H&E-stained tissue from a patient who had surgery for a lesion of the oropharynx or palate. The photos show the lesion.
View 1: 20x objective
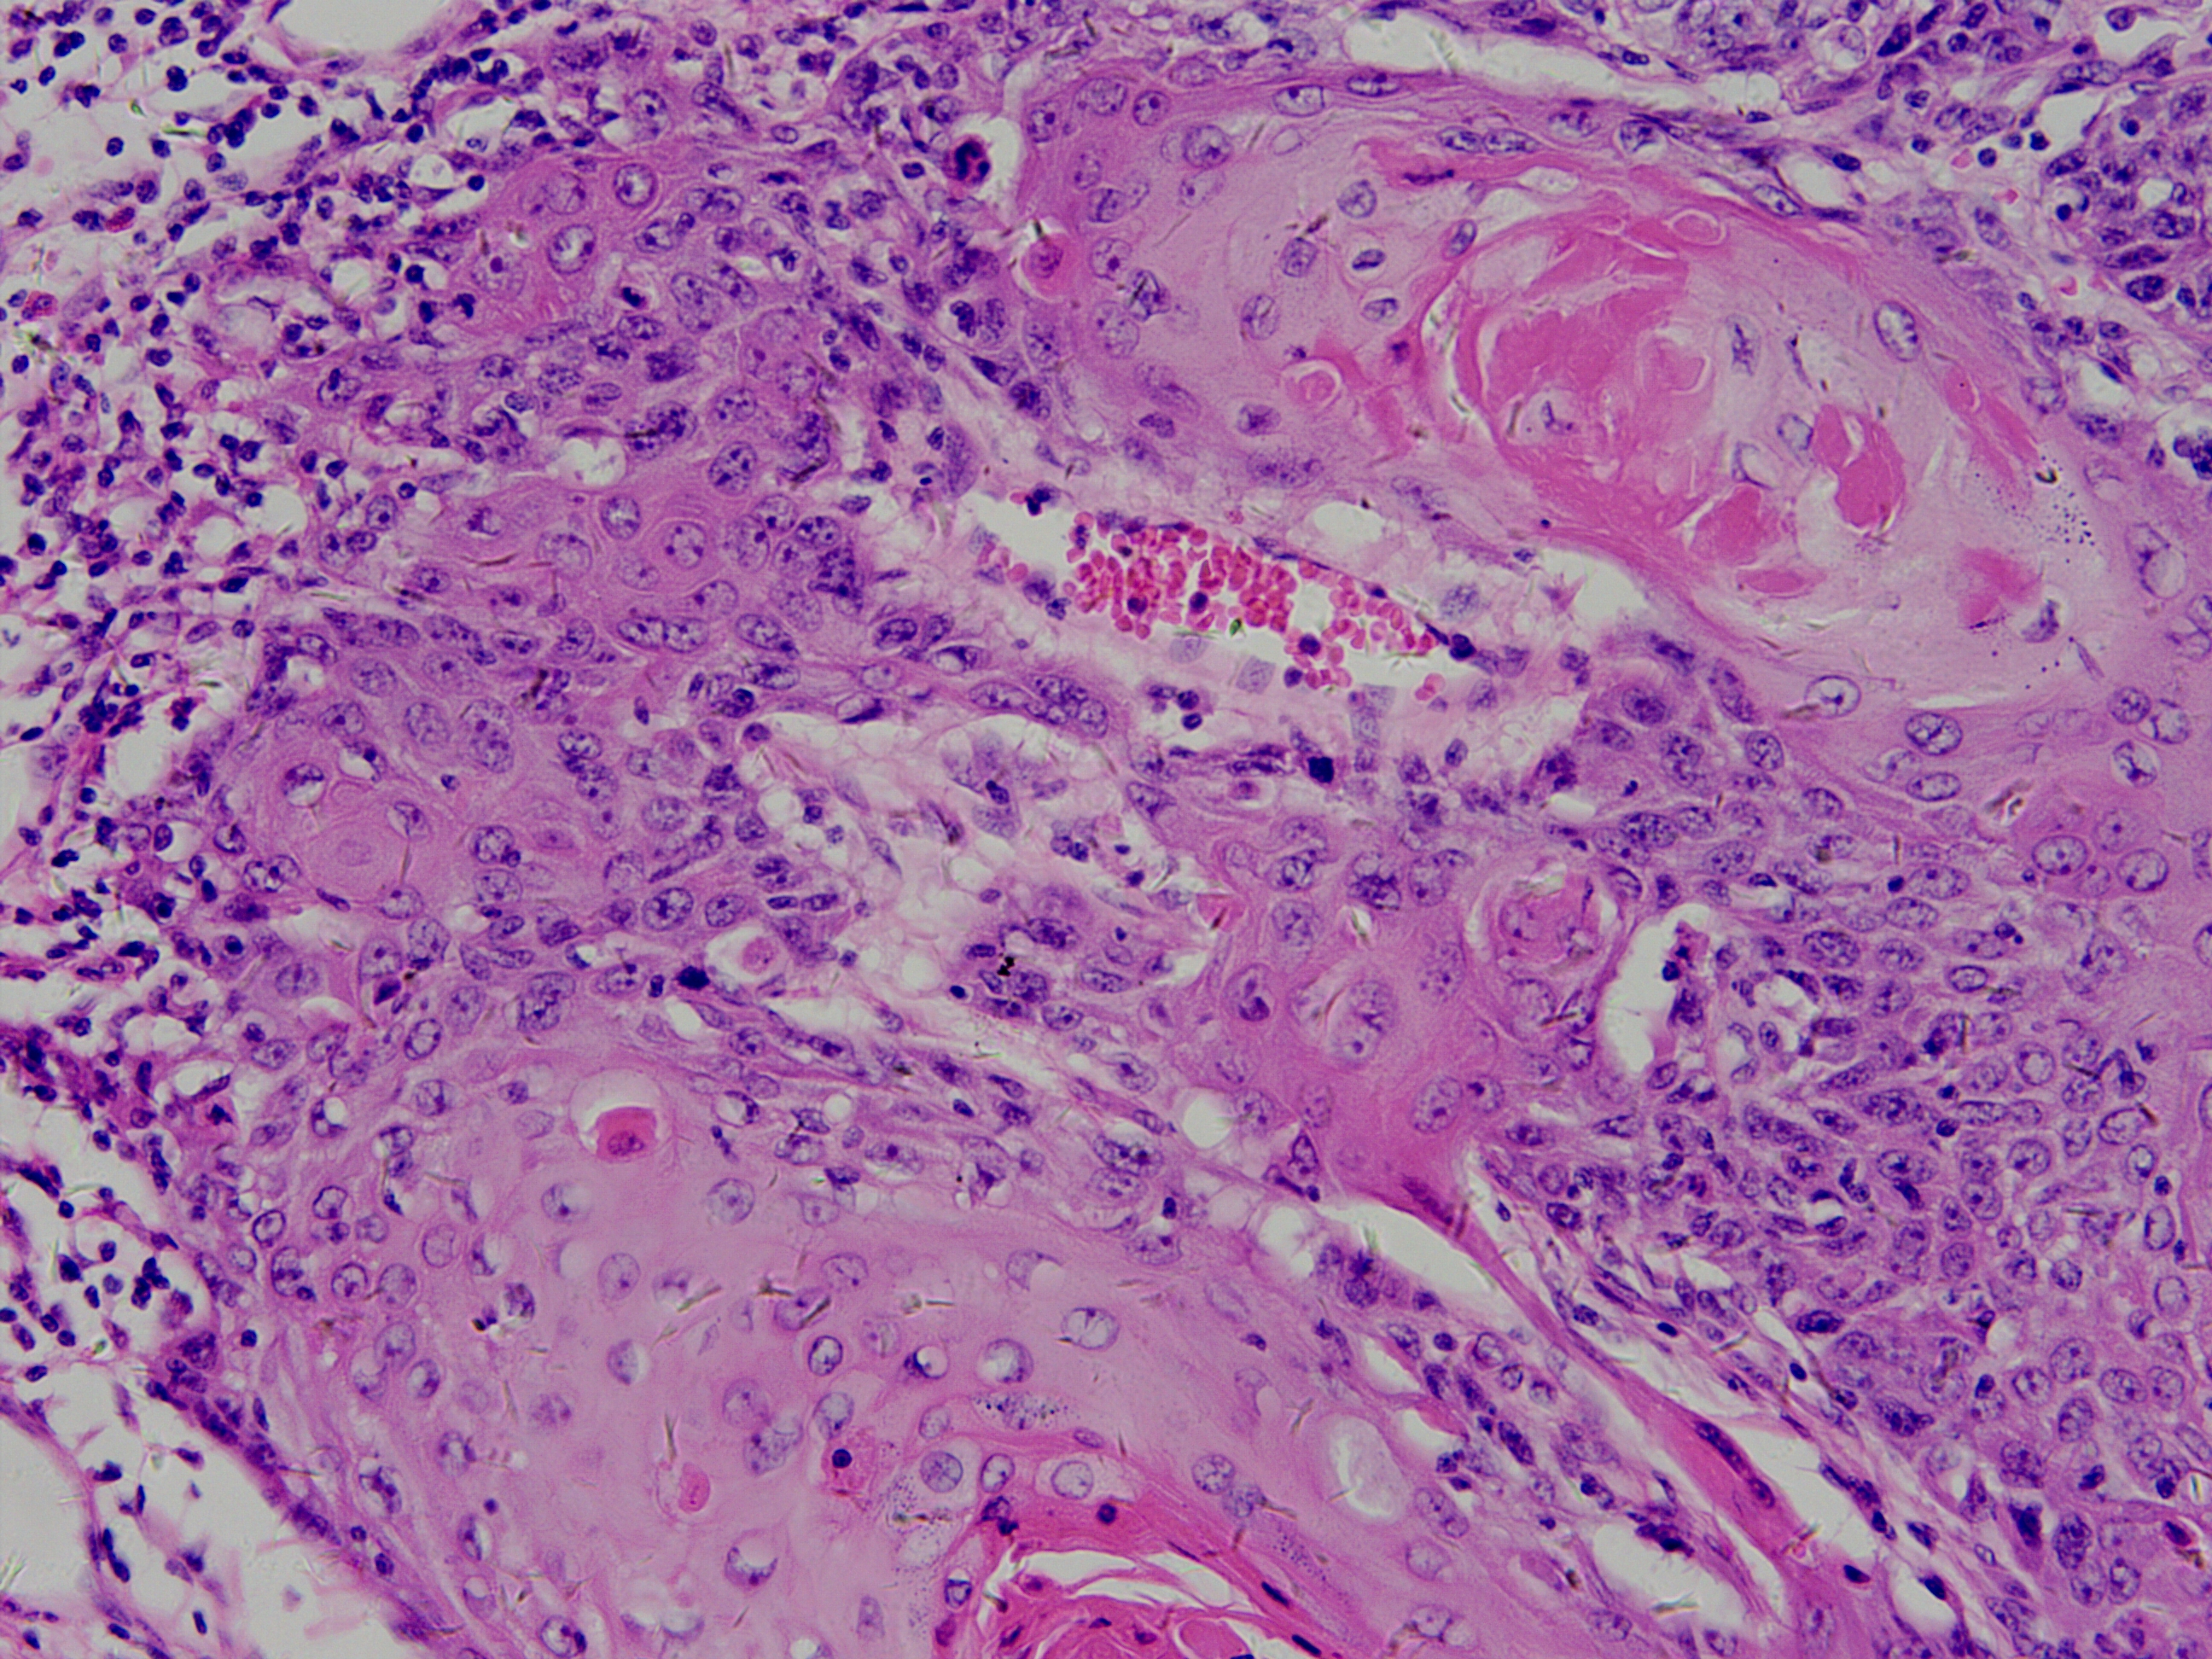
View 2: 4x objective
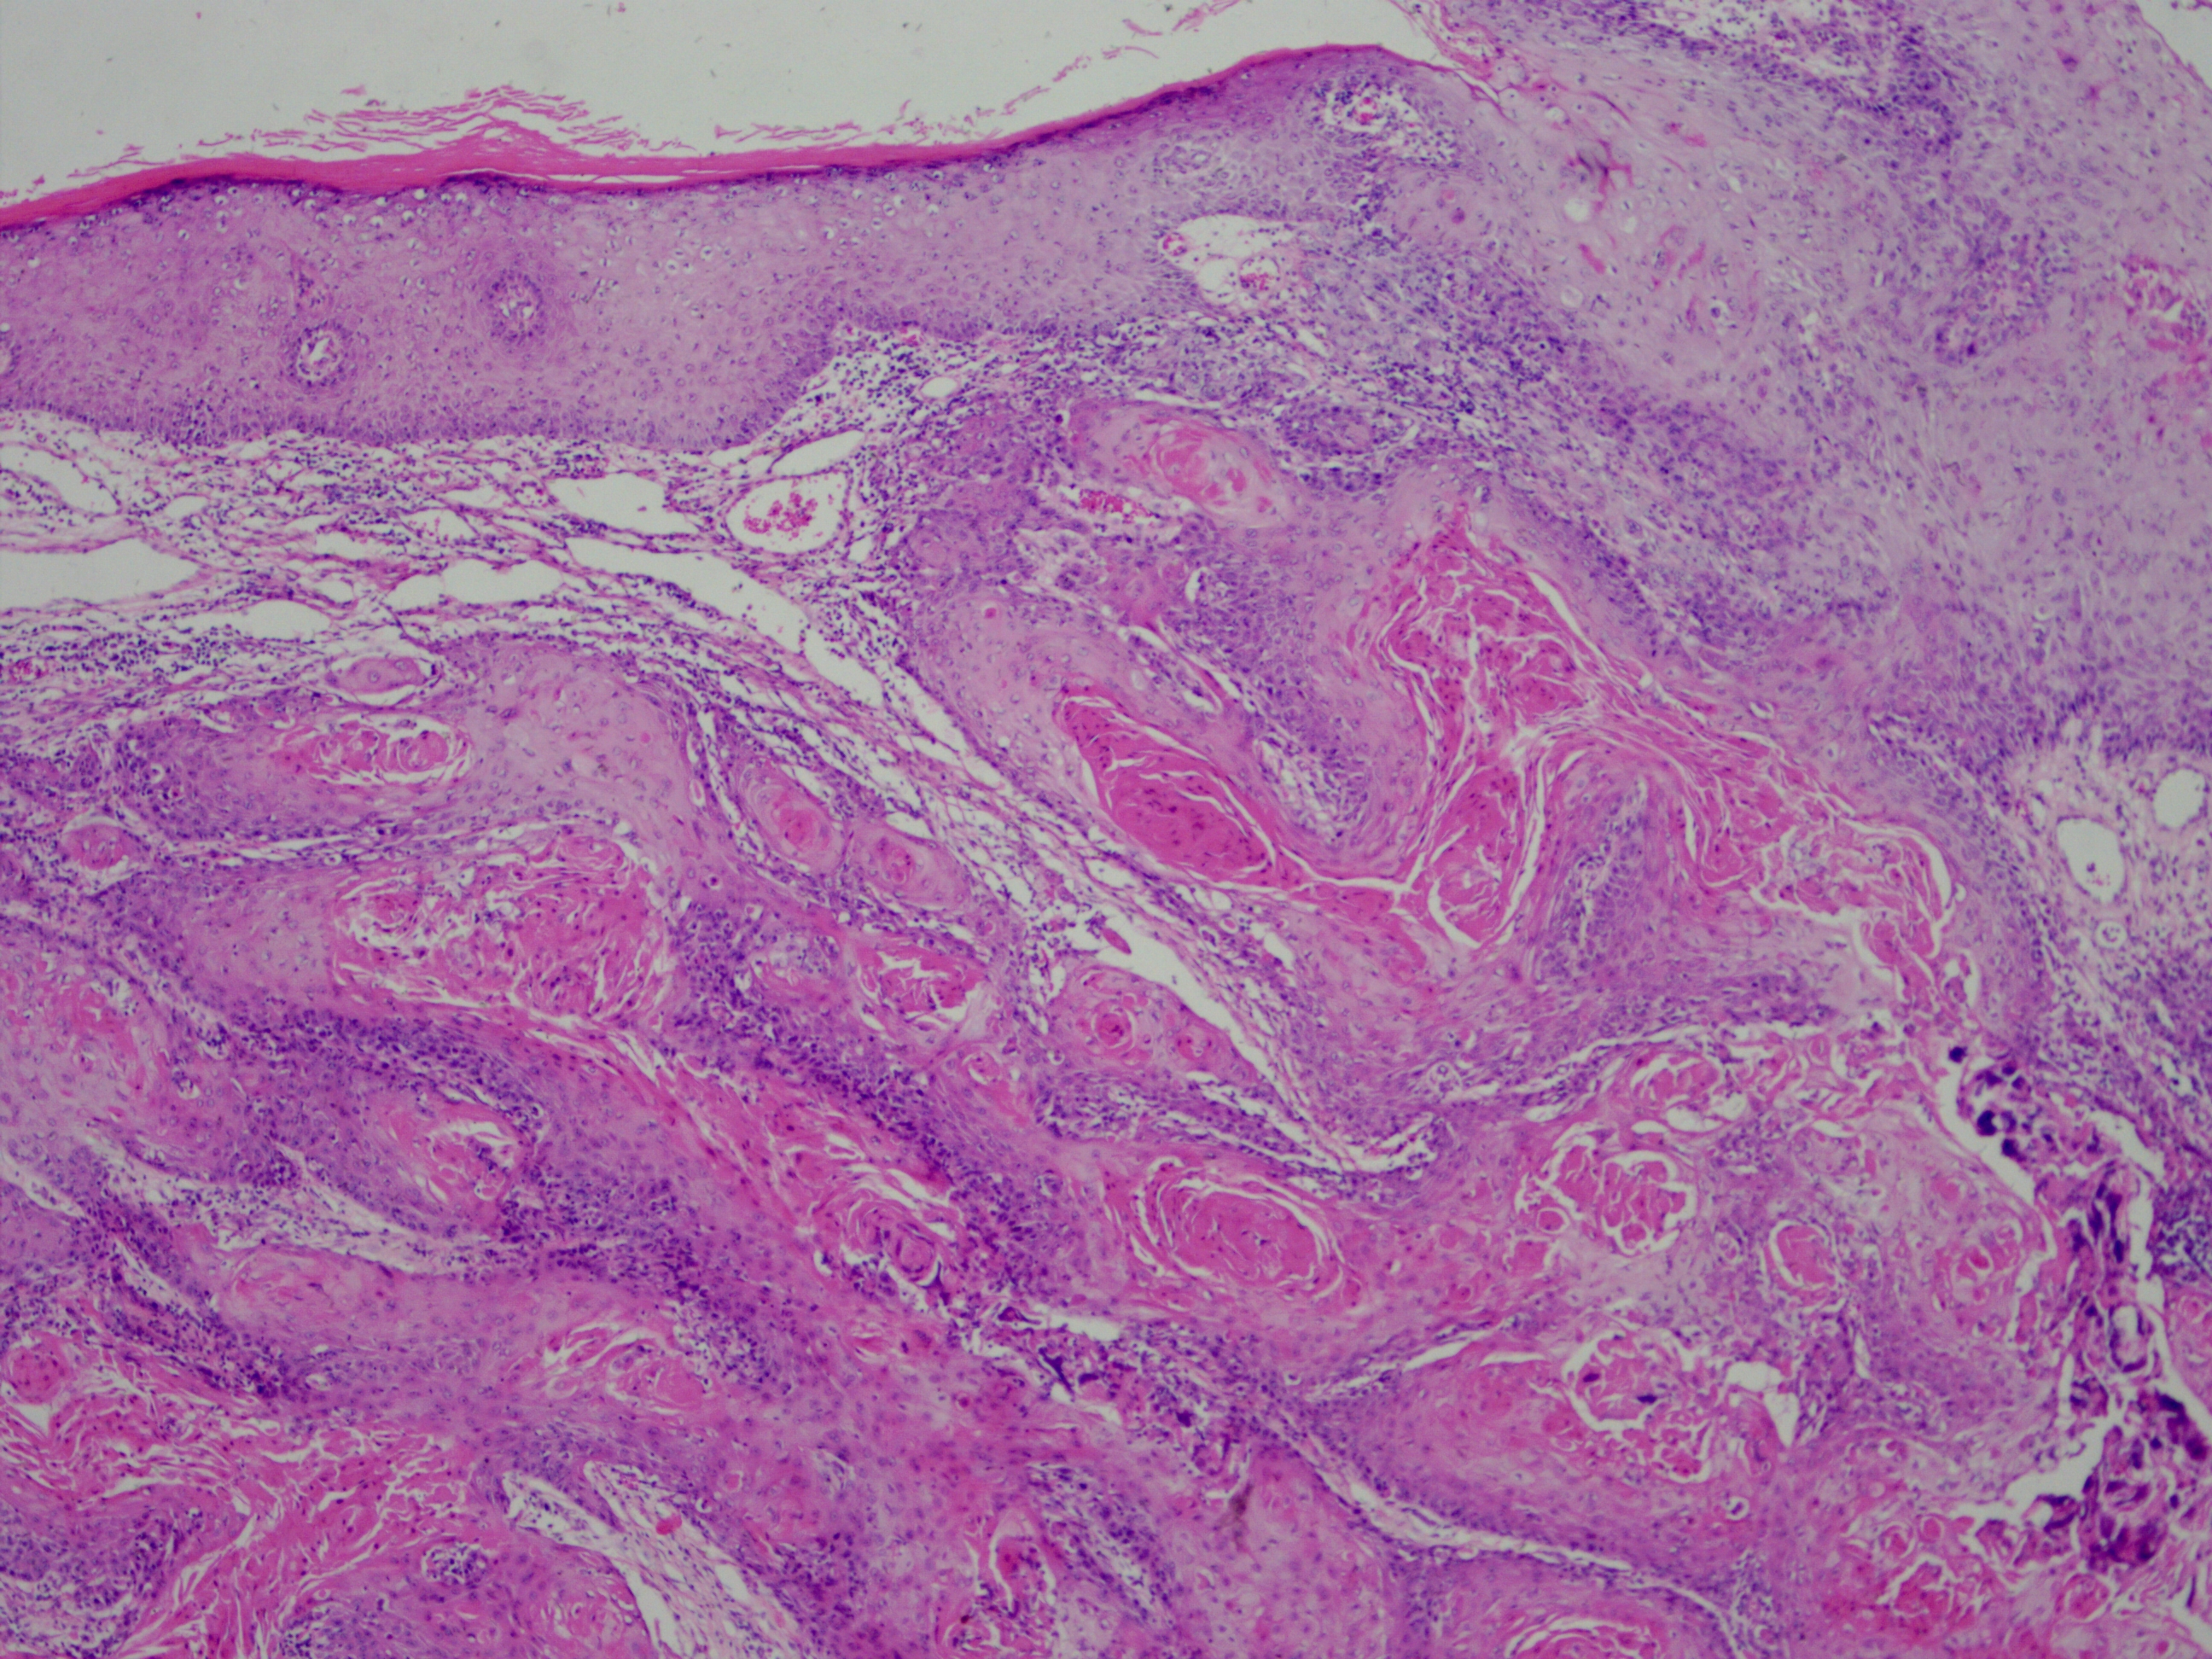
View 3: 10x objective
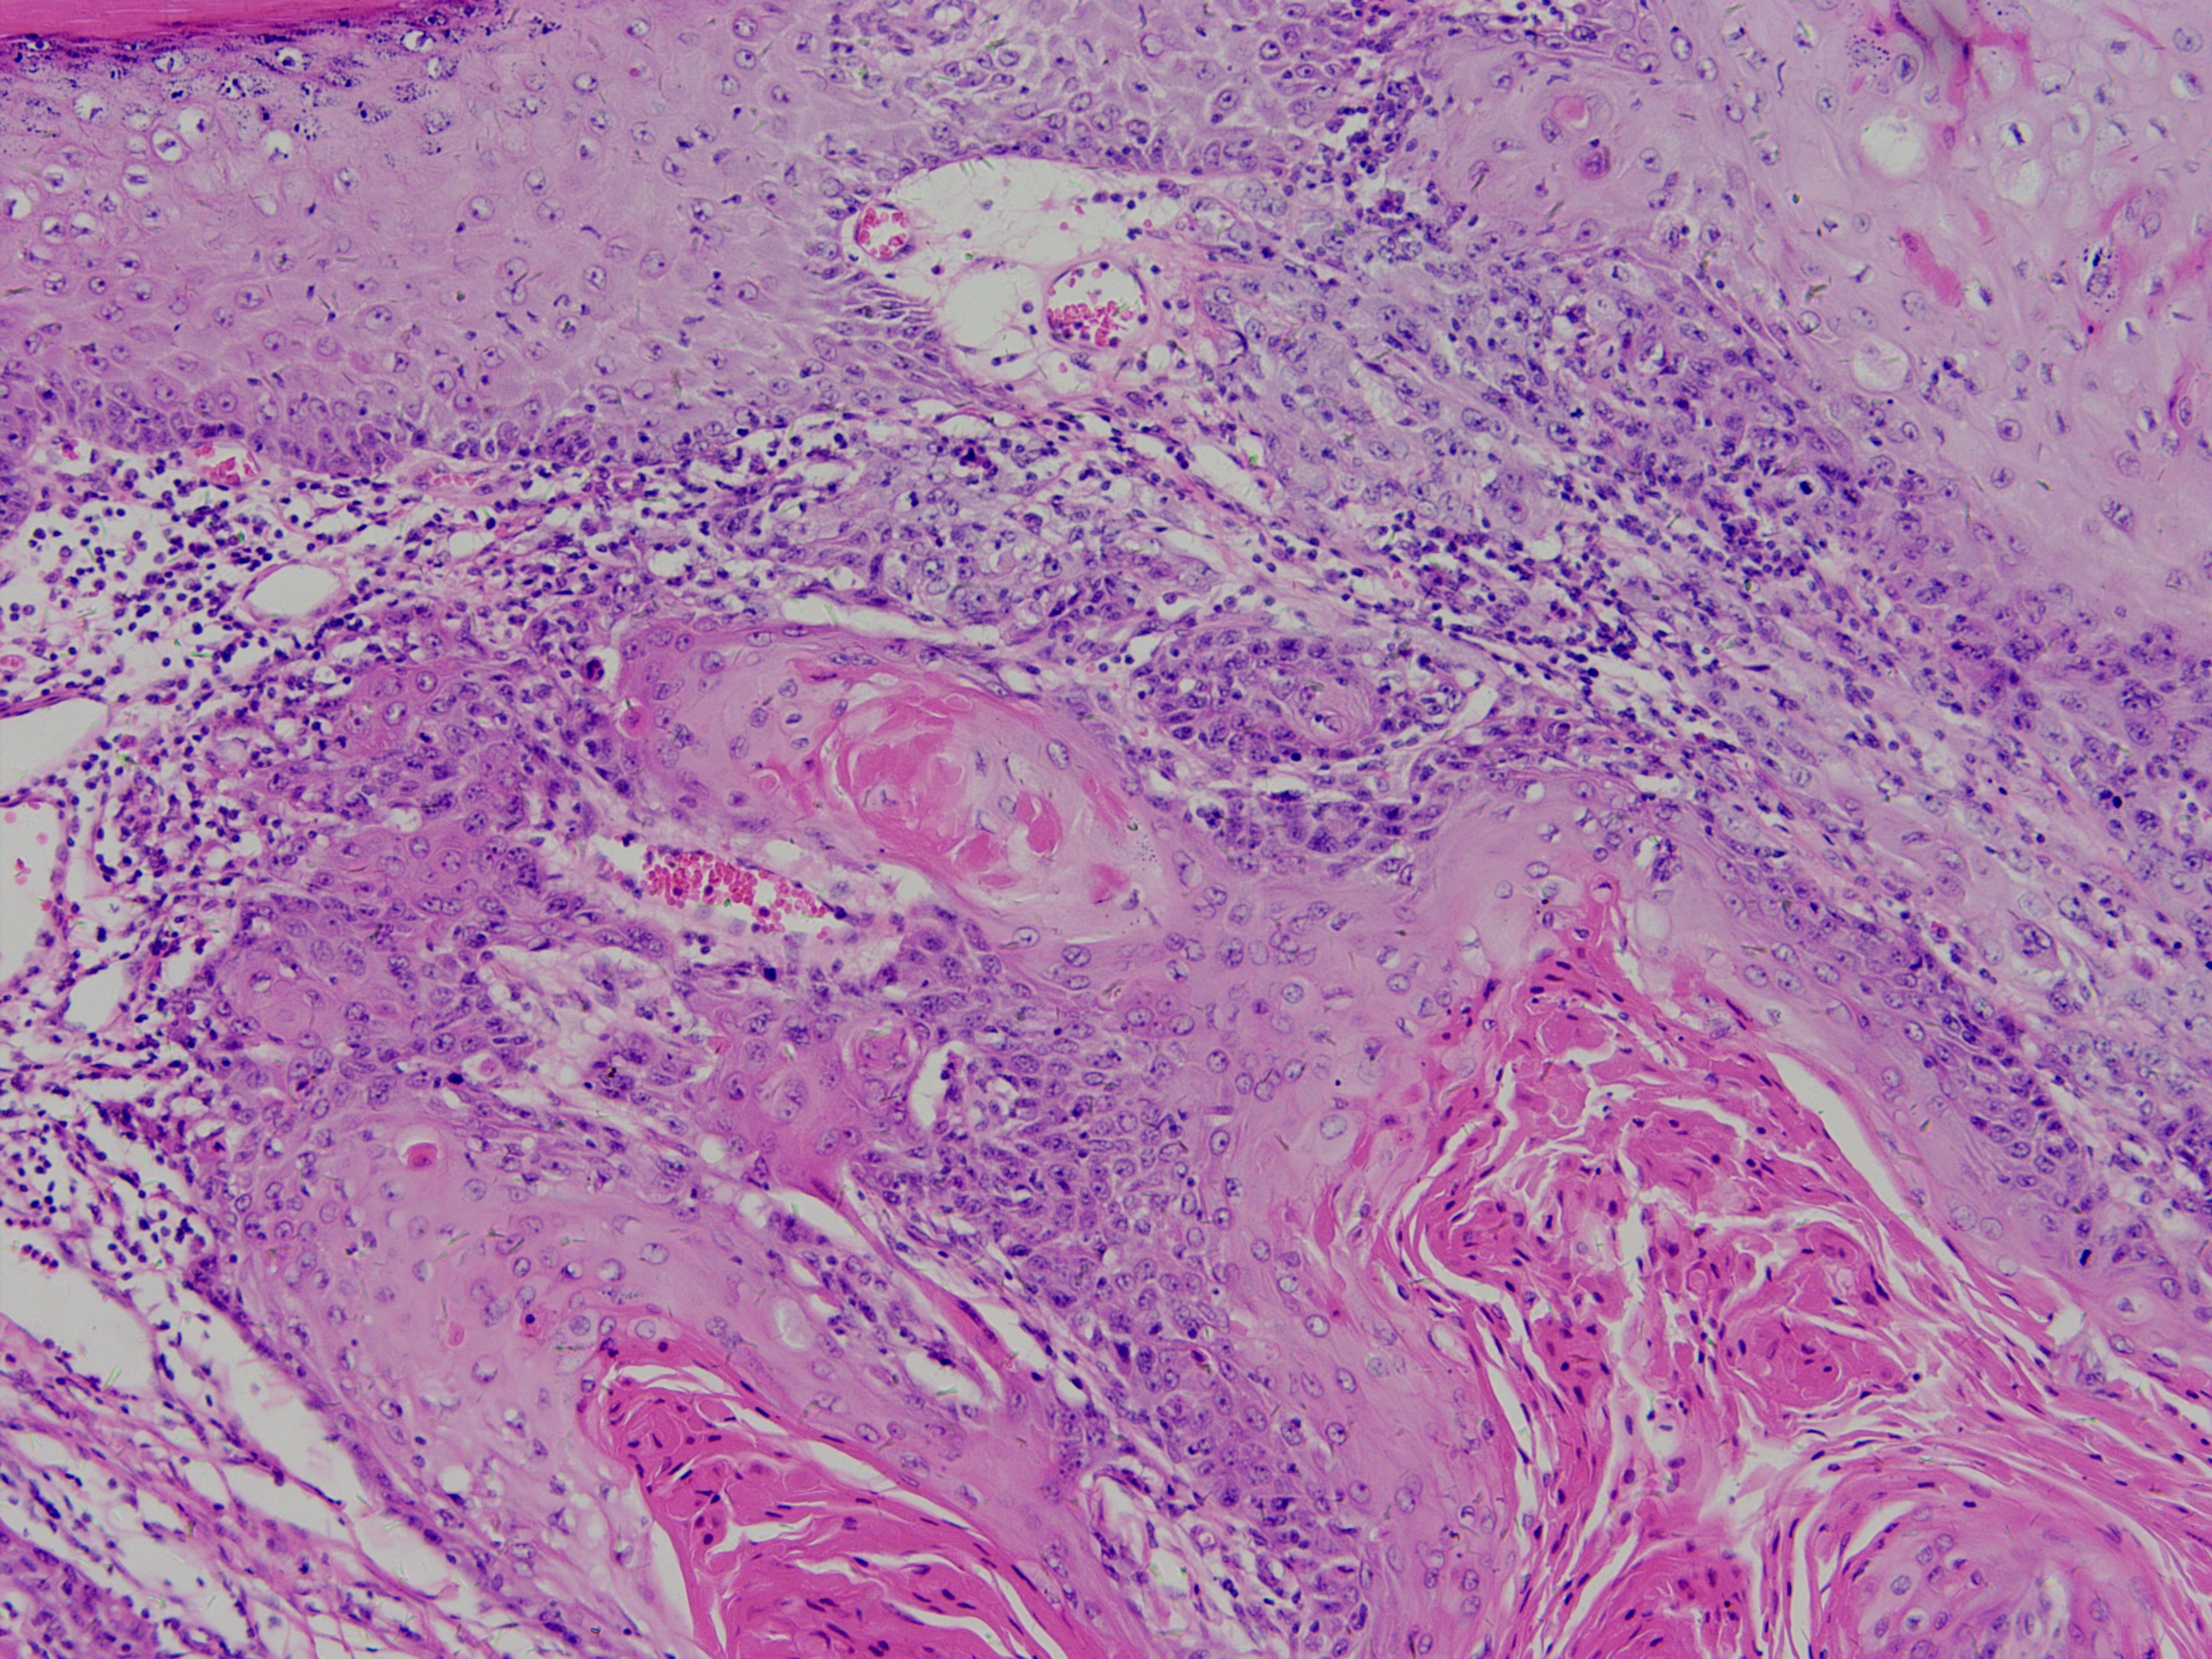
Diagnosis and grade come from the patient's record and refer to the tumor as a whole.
Pathology gave a diagnosis of squamous cell carcinoma, well differentiated.